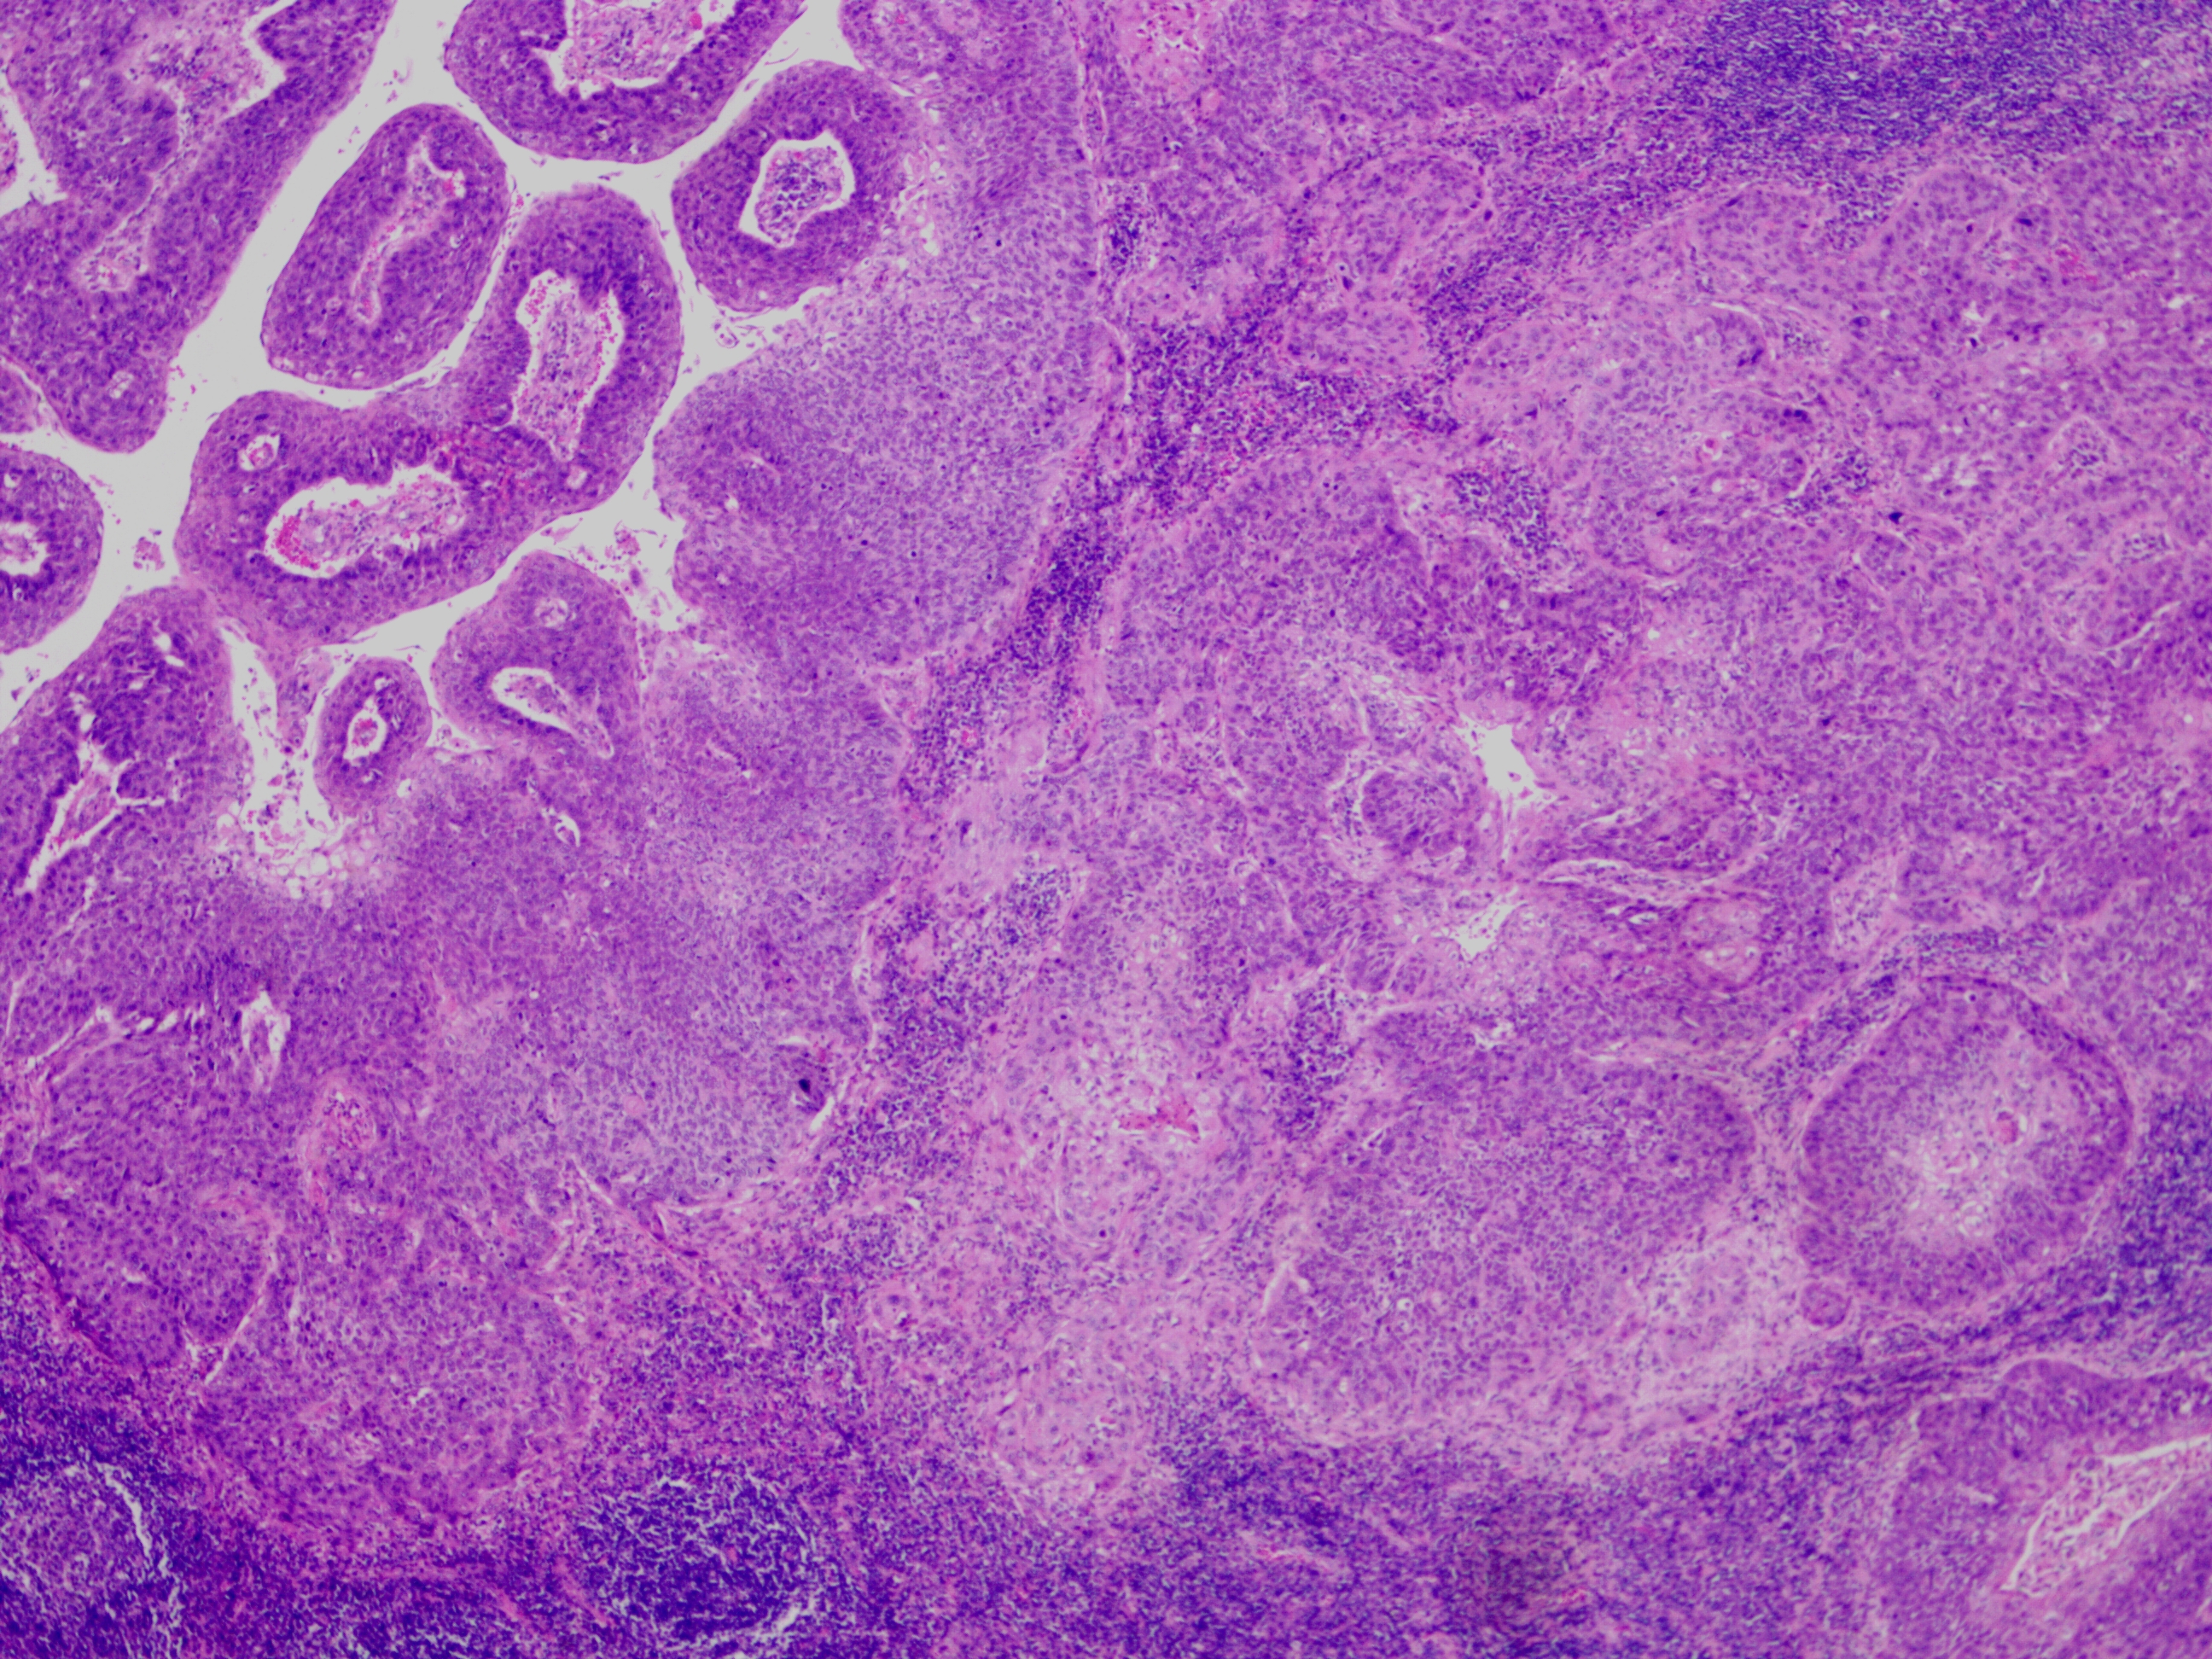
Above: 4× objective.
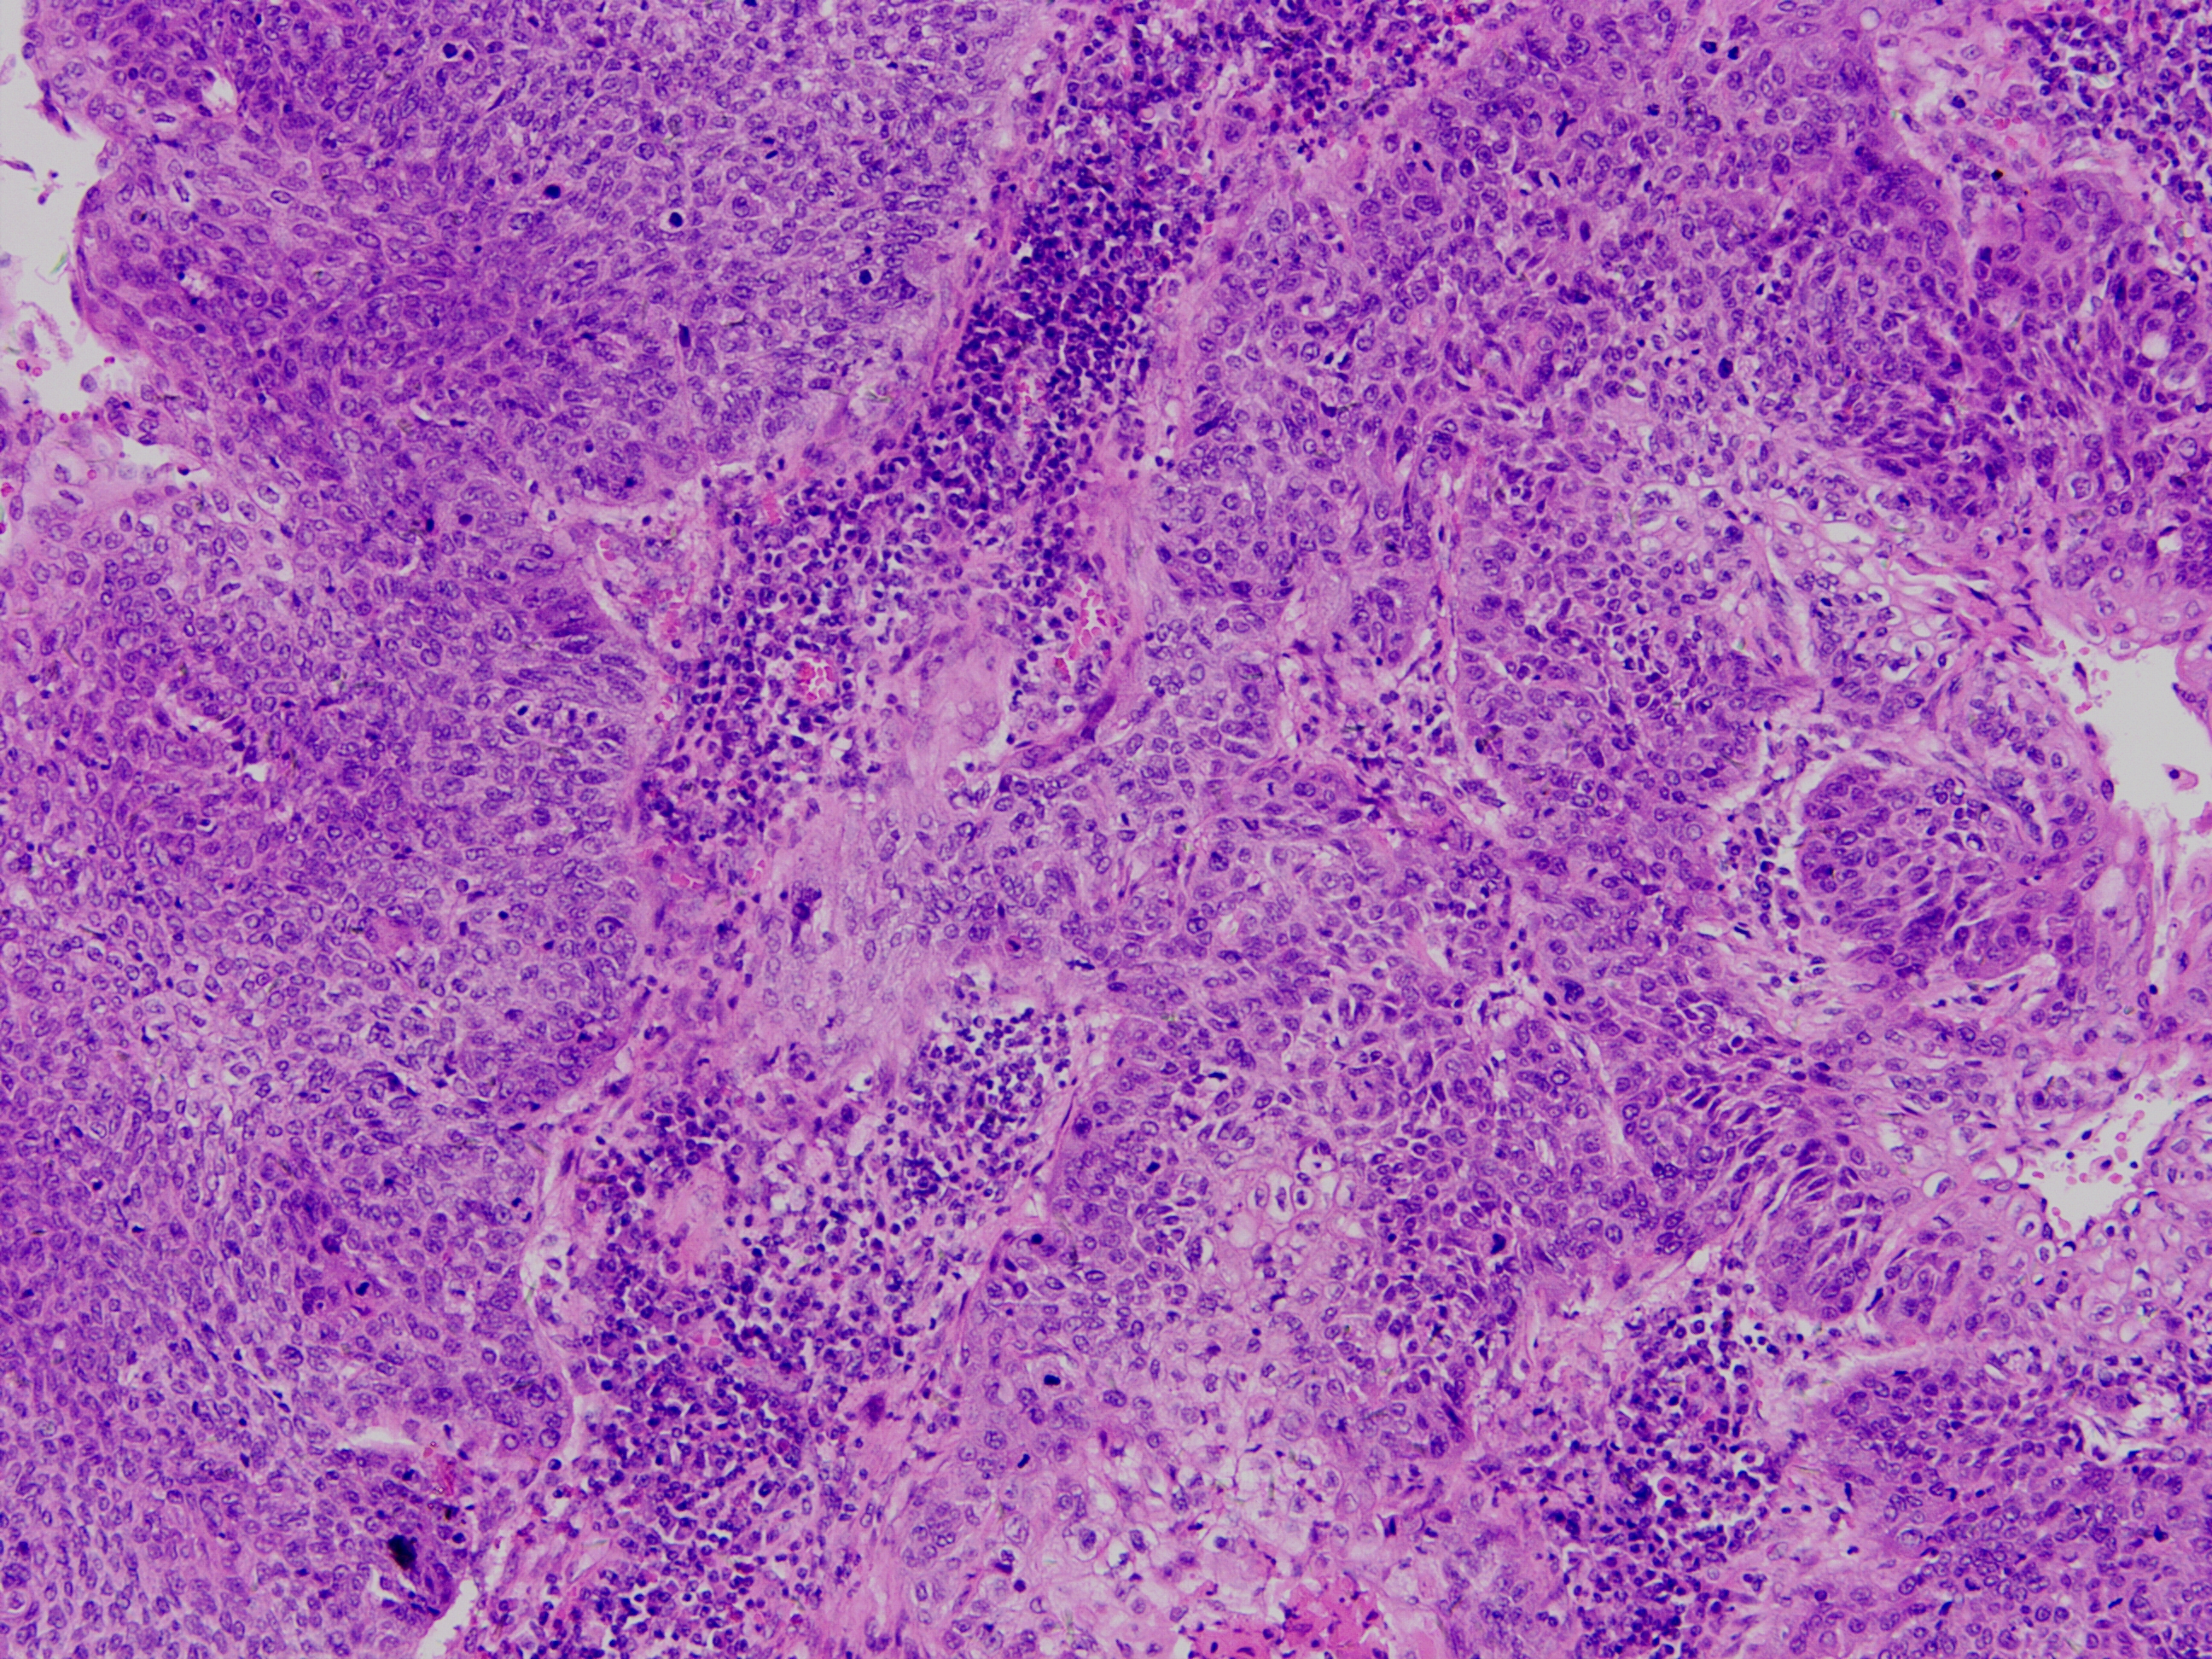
Above: 10× objective.
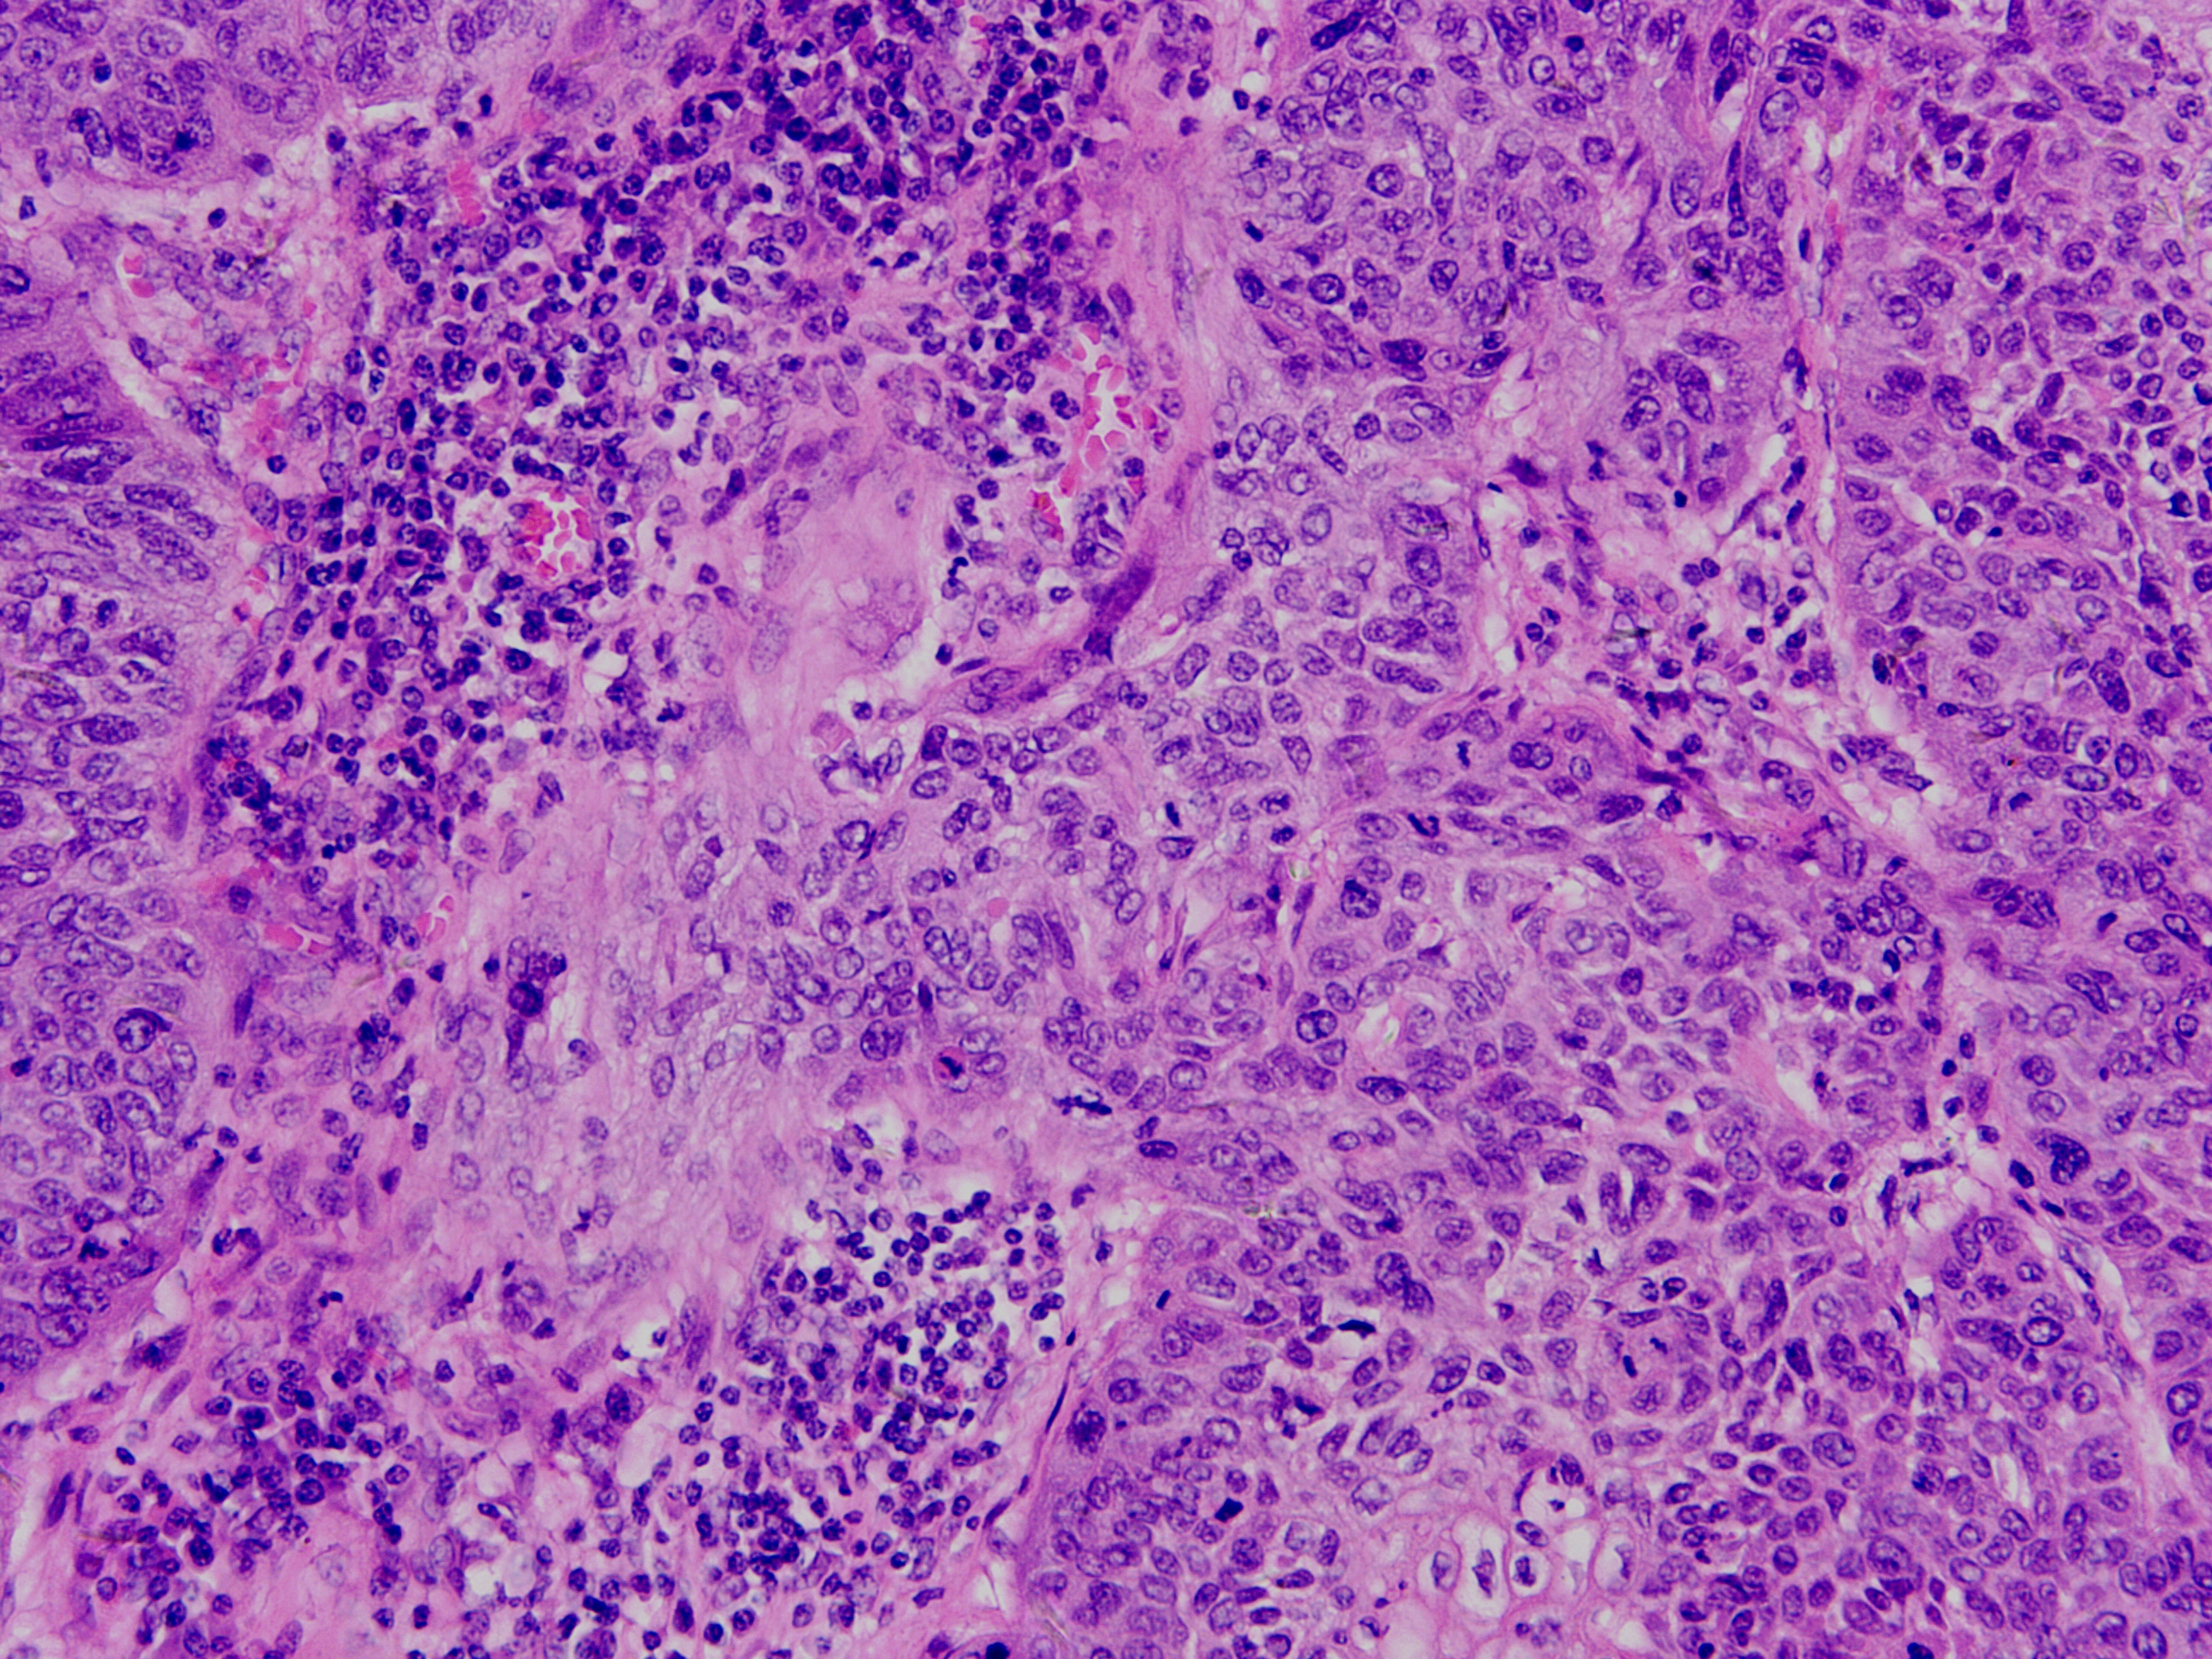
Above: 20× objective.
Paraffin section from the gingiva or jaw, H&E: three microscope photos from the central part of the tumor.
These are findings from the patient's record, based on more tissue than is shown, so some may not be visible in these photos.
The tumor was diagnosed as squamous cell carcinoma, moderately differentiated. The record also documents intravascular tumor emboli. There is no record of perineural invasion or regional lymph node metastasis. The record gives the surgical margin as negative.